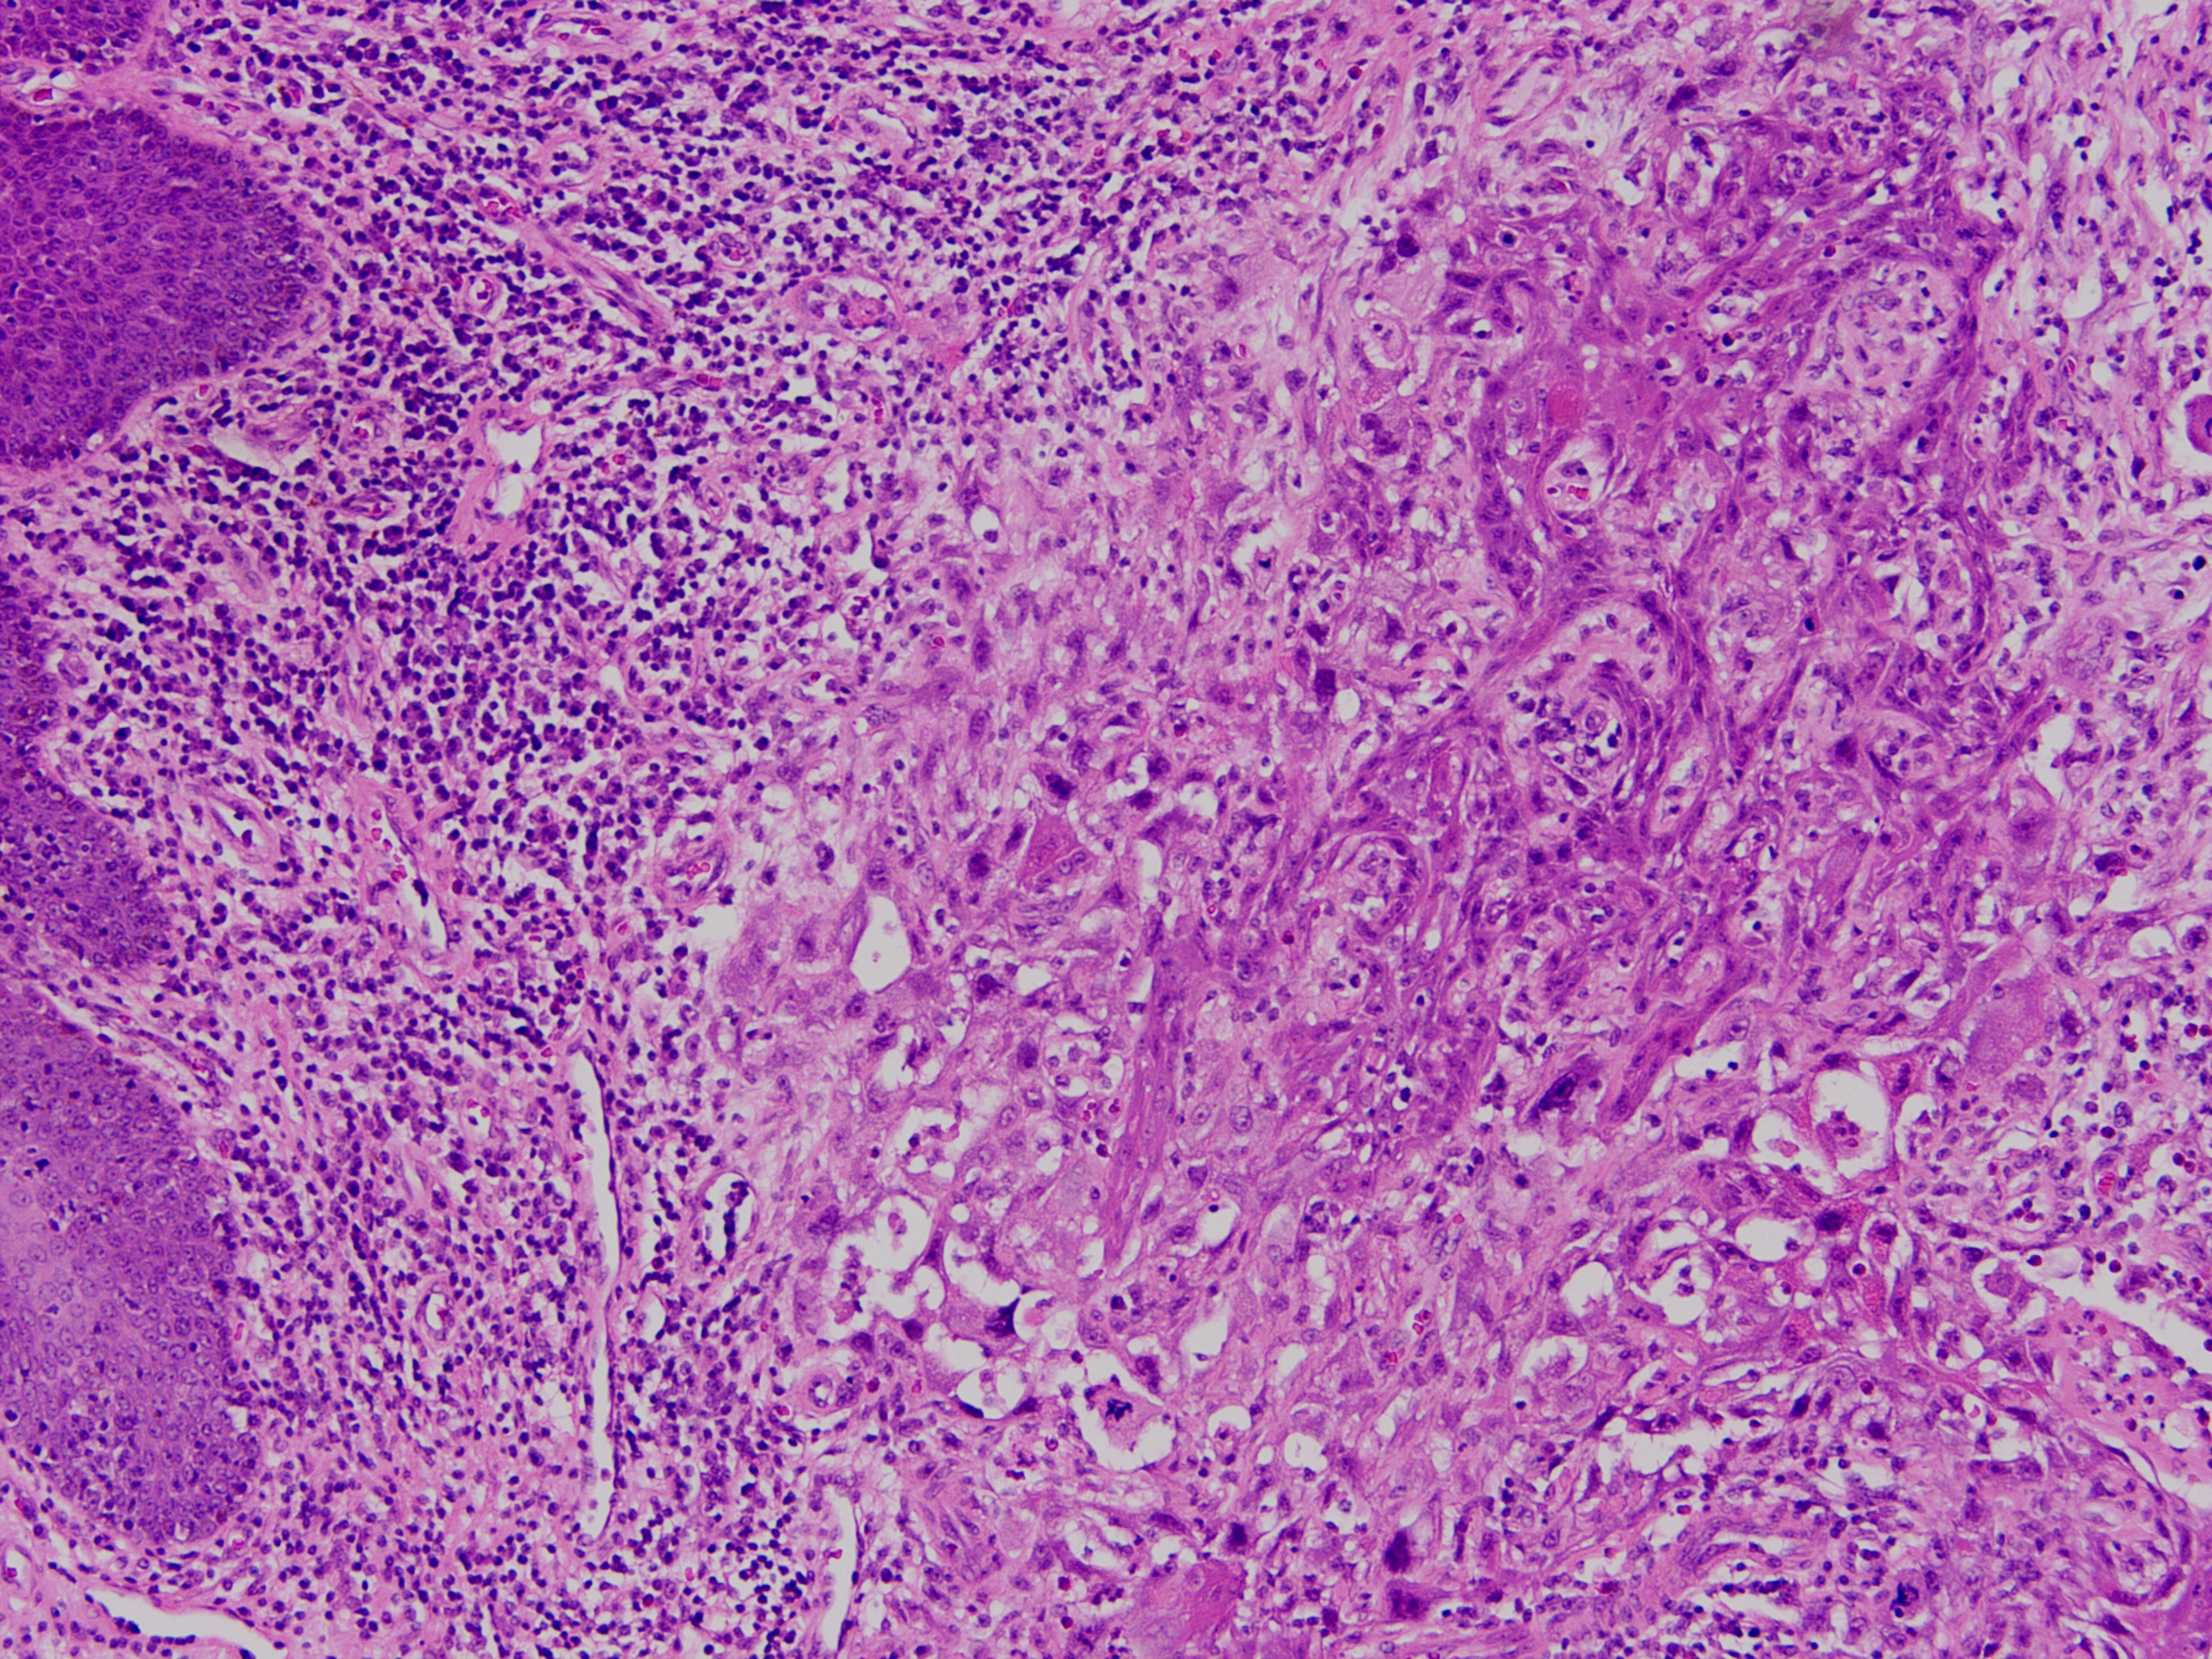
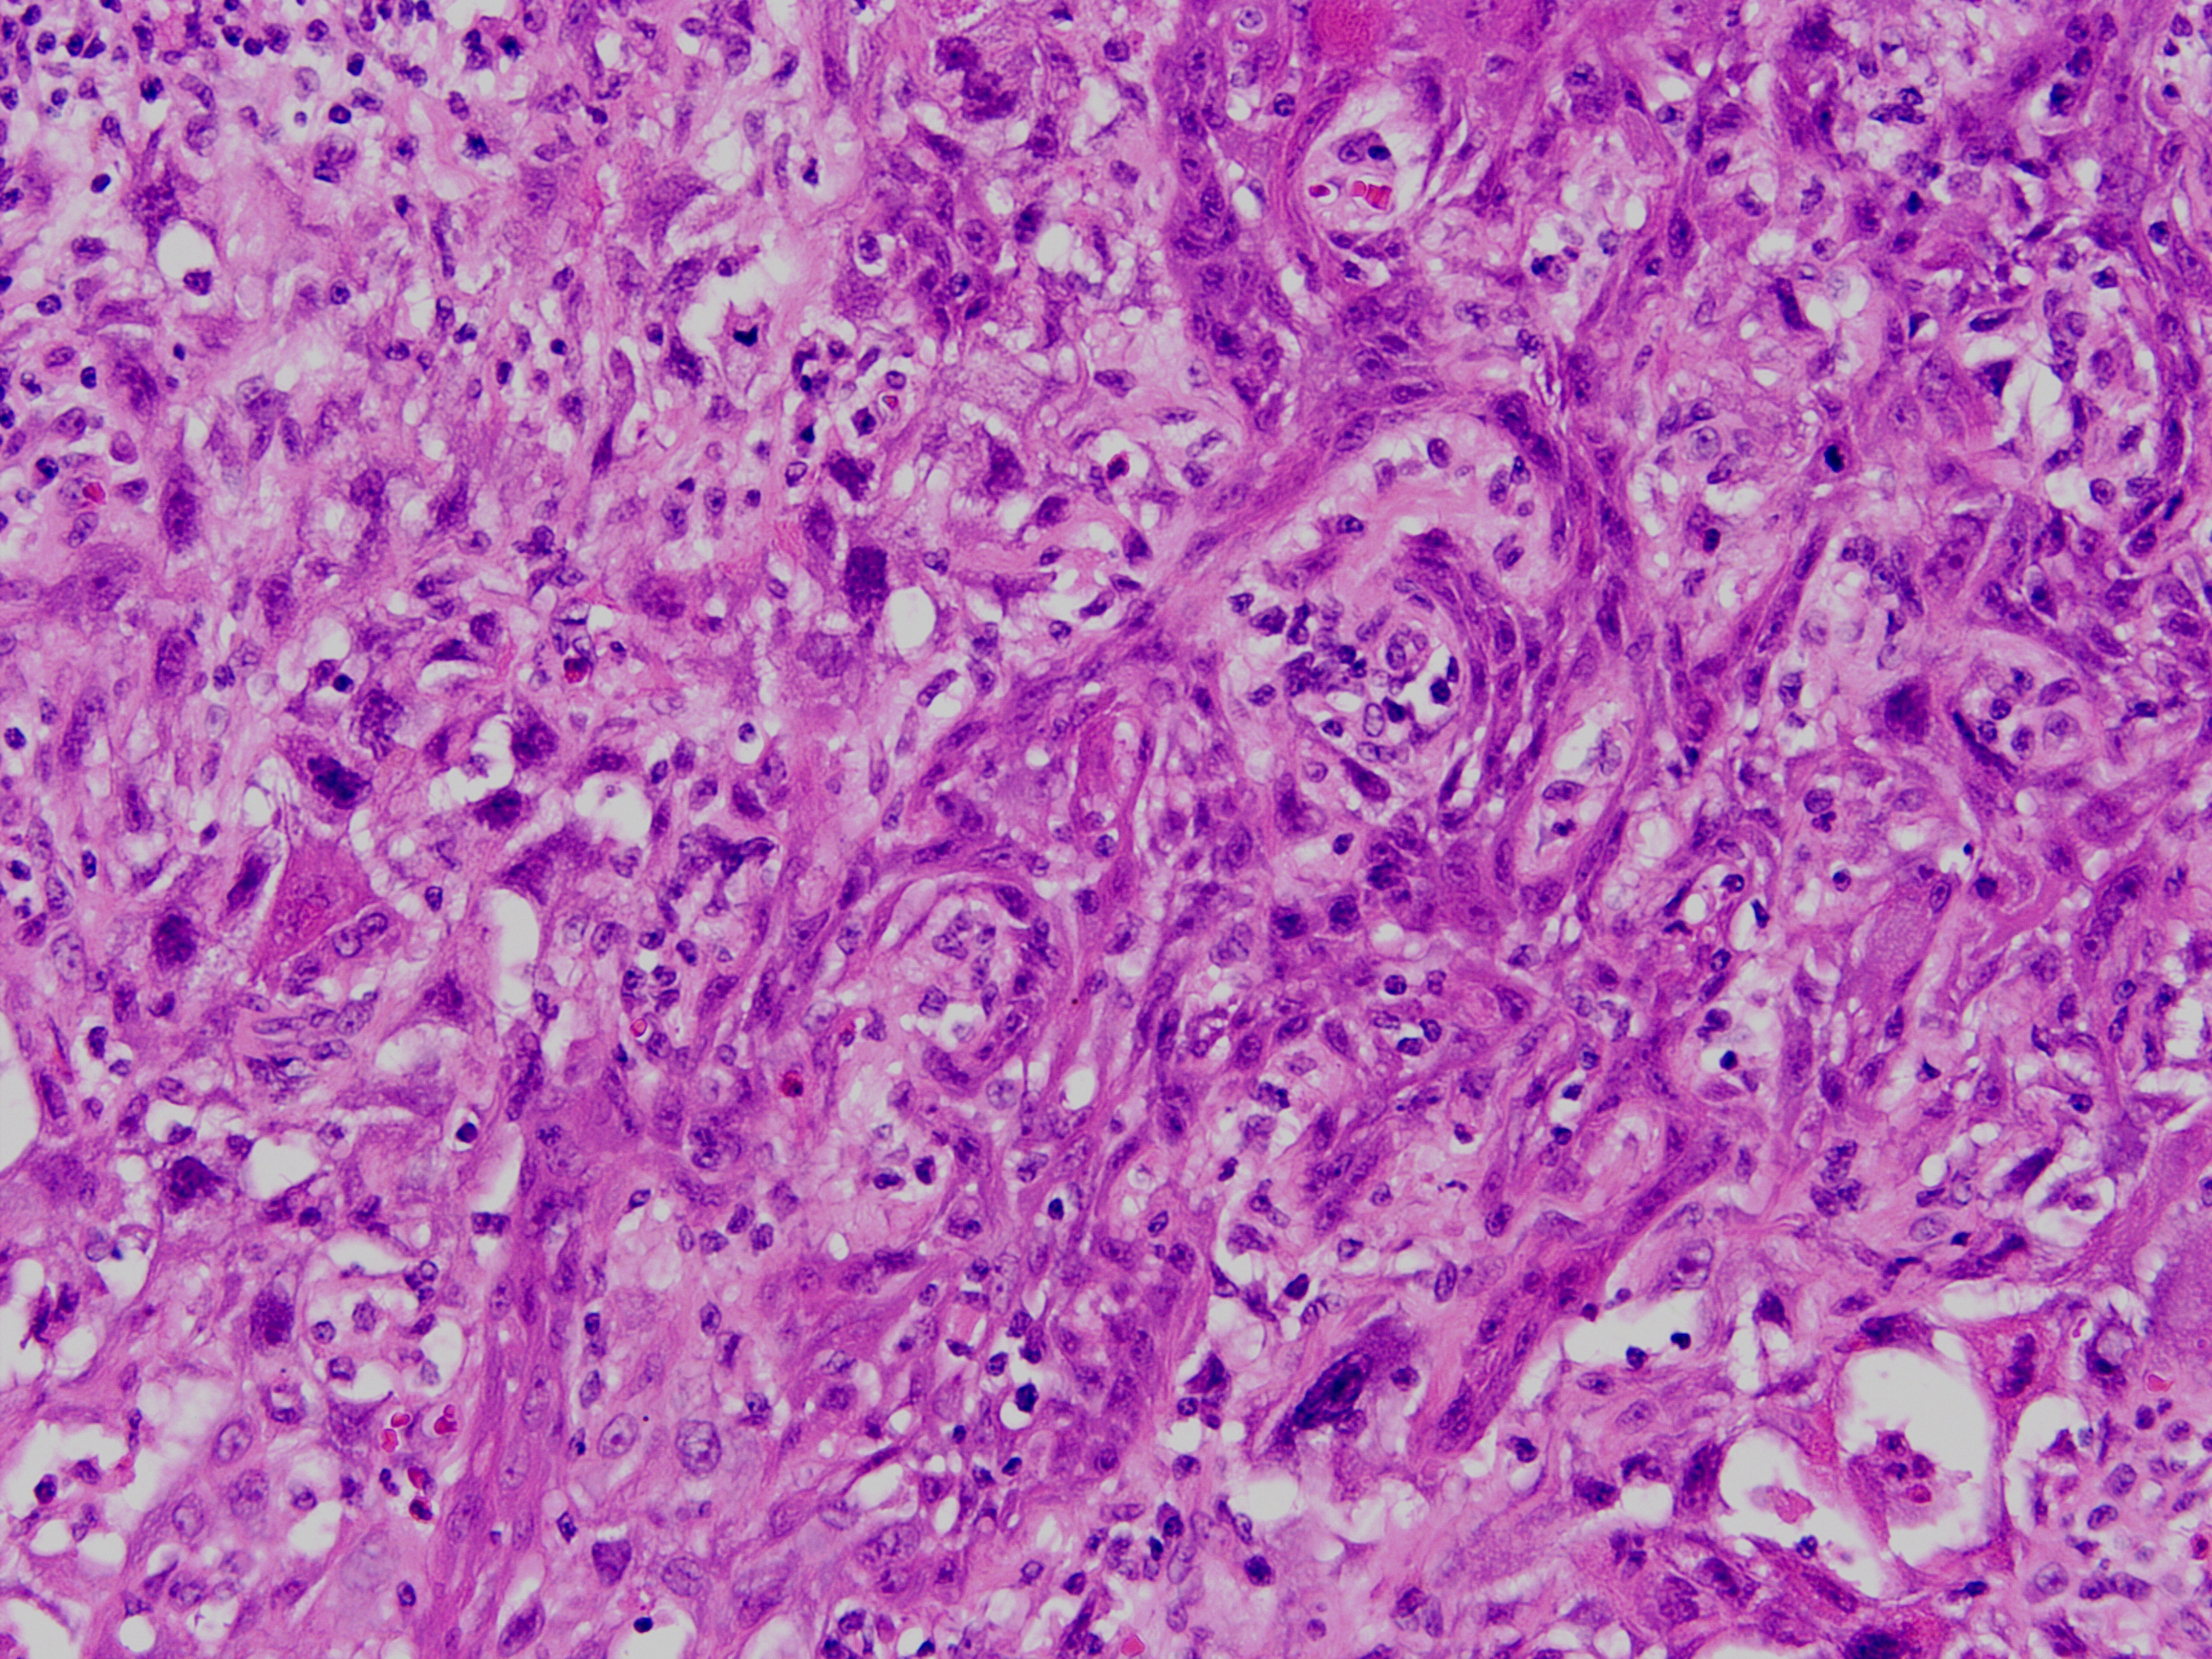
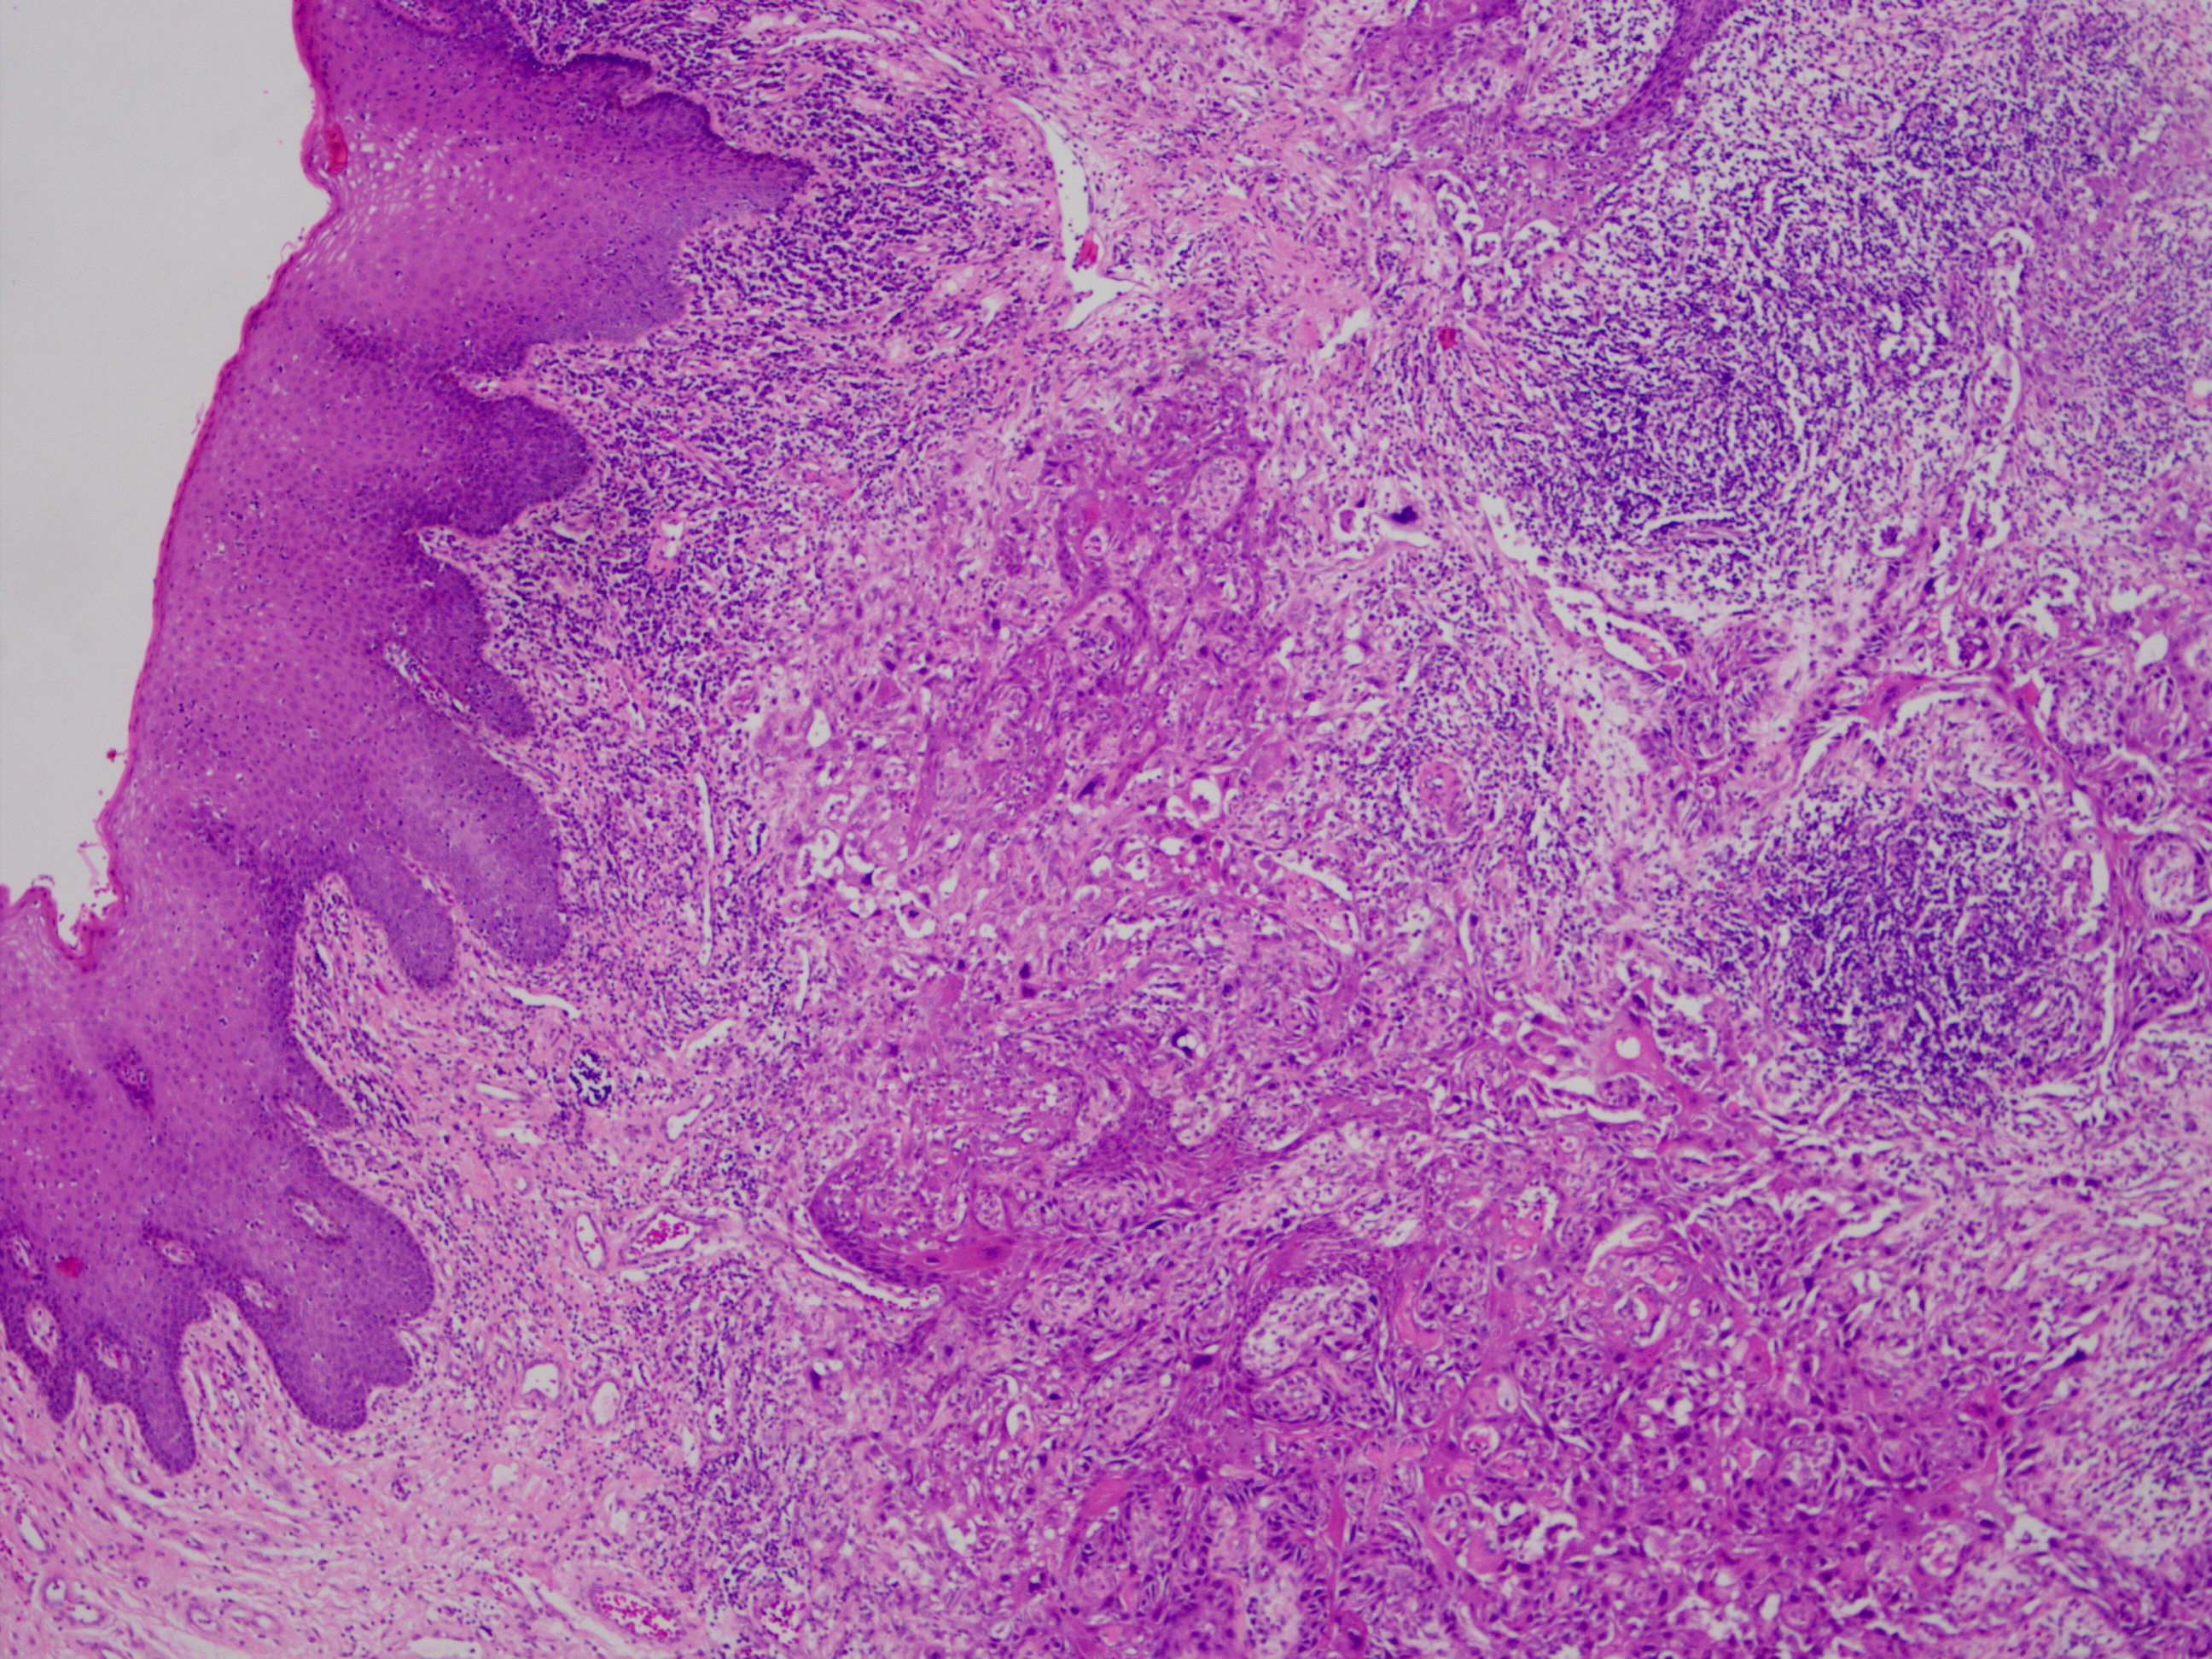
Light microscopy, hematoxylin and eosin stain, tissue from the mouth or throat. In view is the tumor at ×100, ×200 and ×40, in that order.
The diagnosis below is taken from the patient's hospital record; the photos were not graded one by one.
Diagnosis: squamous cell carcinoma
Tumor differentiation: moderately differentiated